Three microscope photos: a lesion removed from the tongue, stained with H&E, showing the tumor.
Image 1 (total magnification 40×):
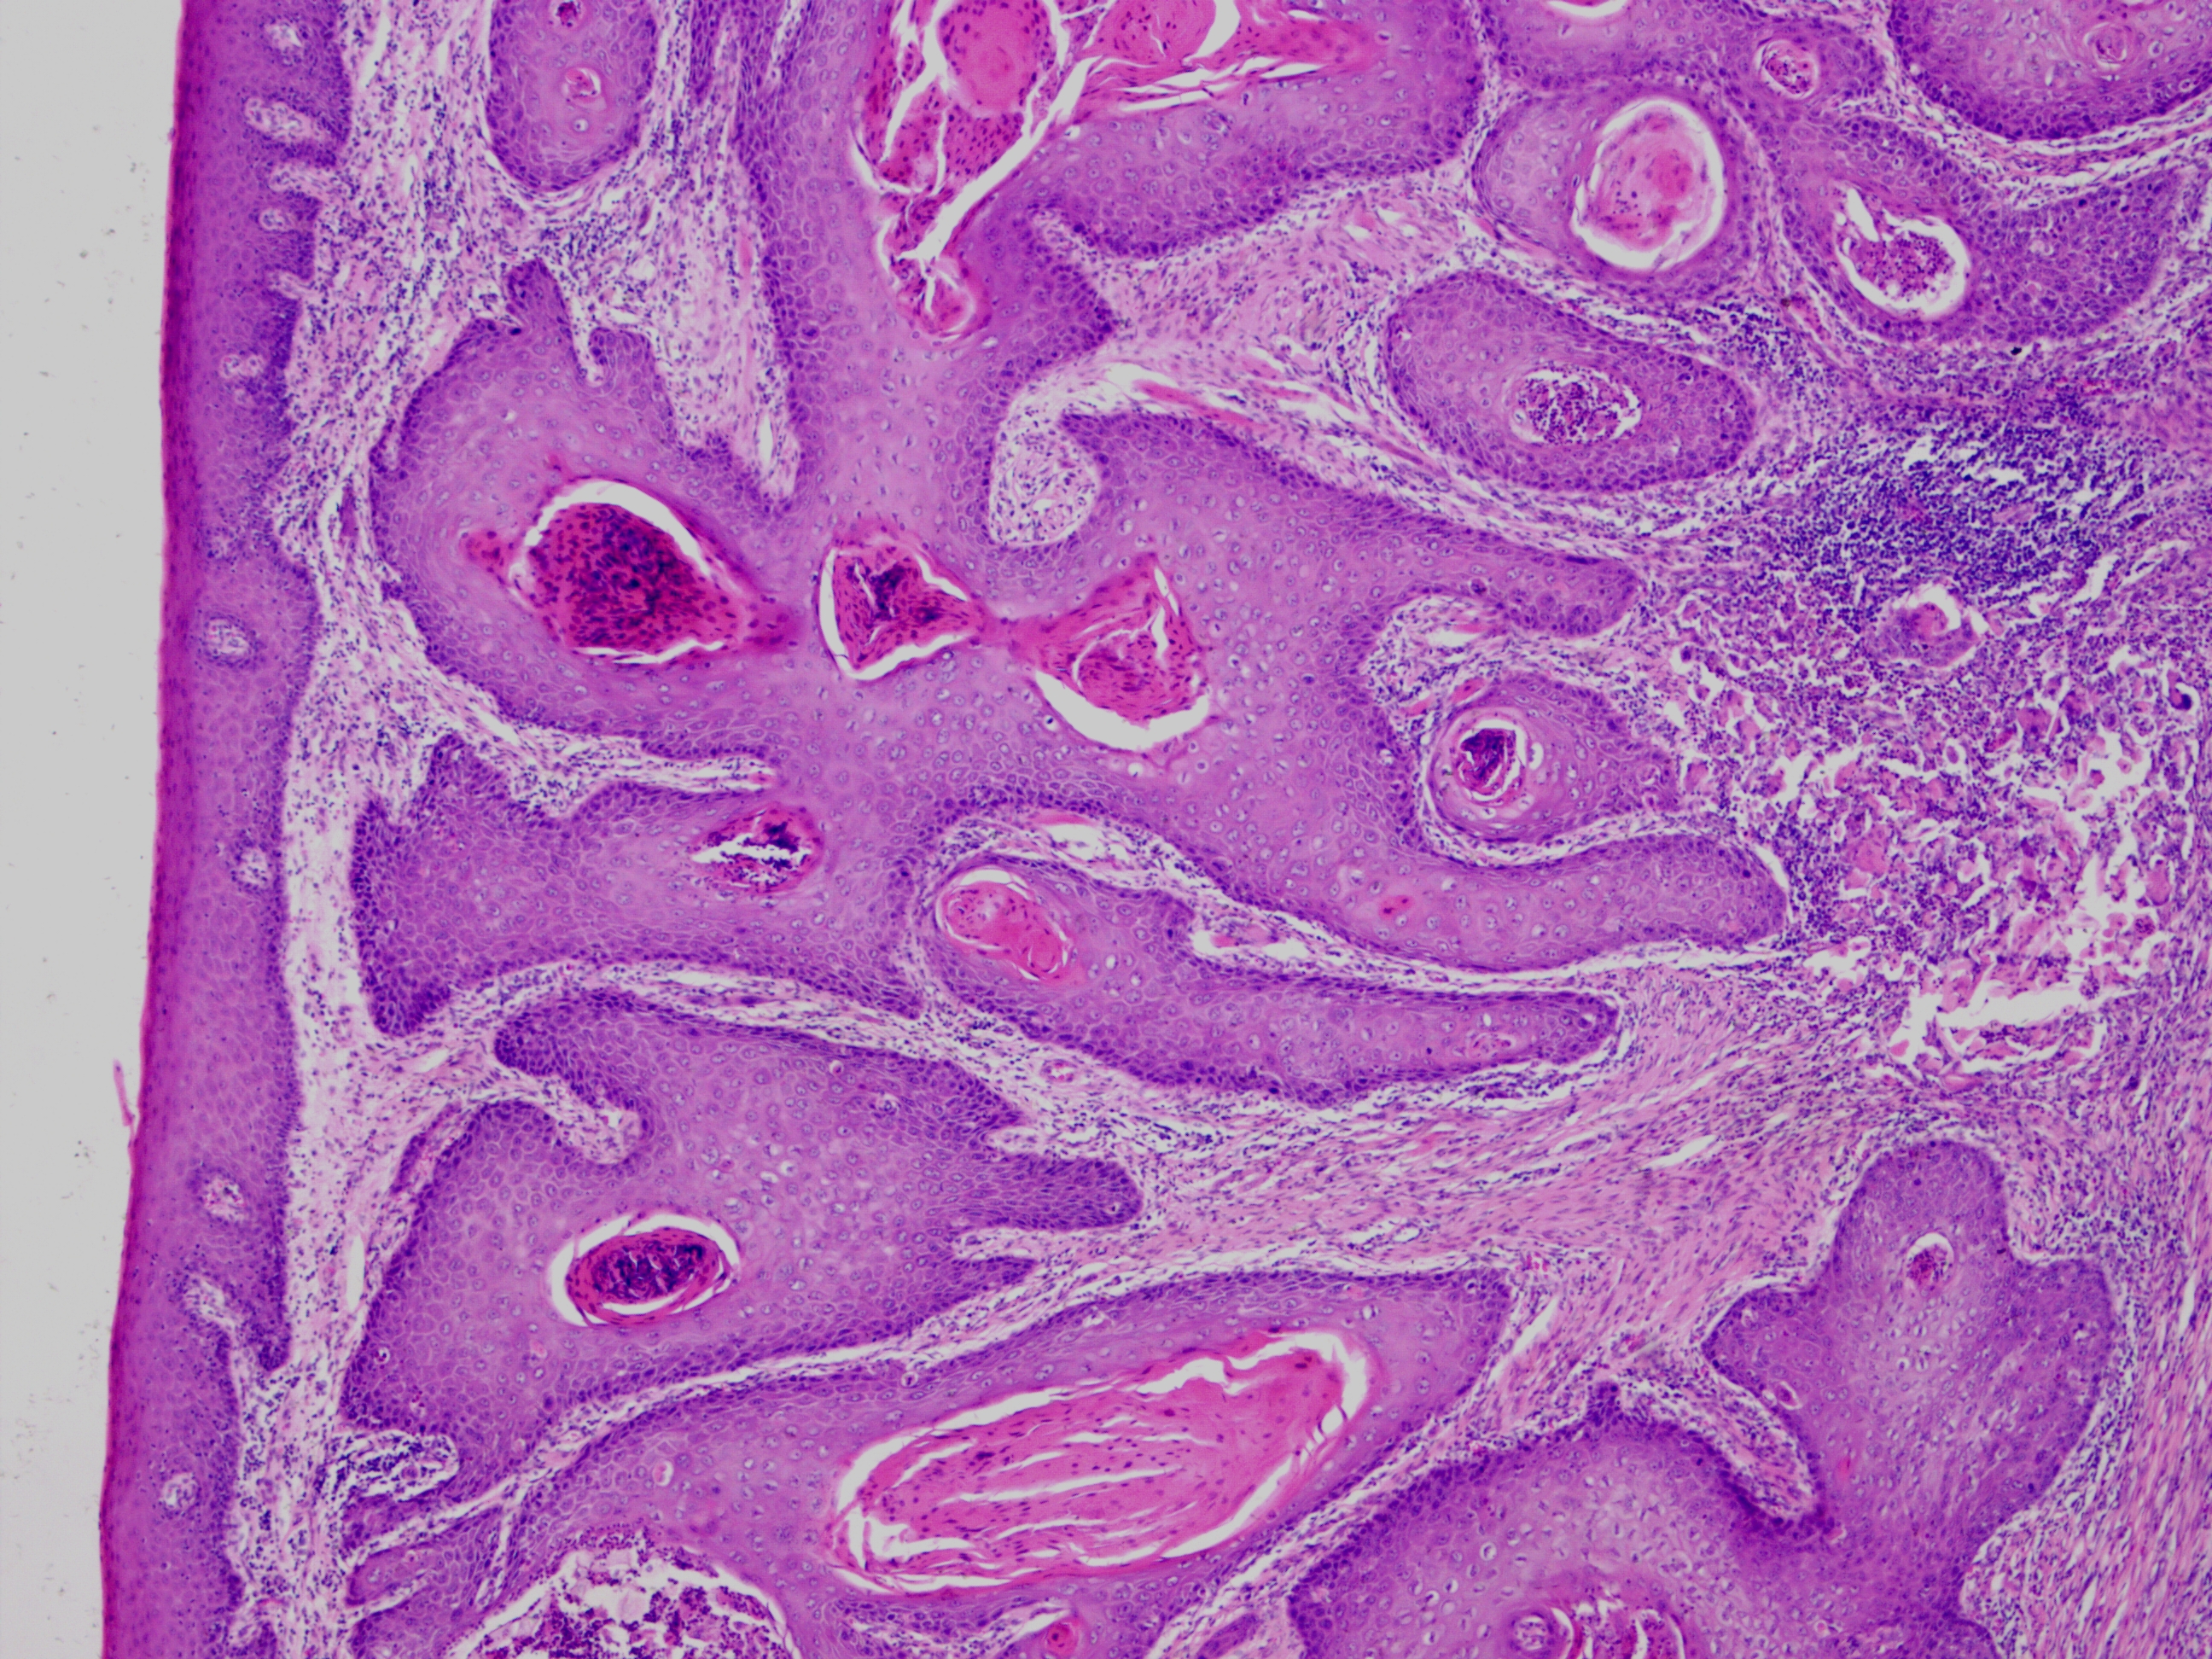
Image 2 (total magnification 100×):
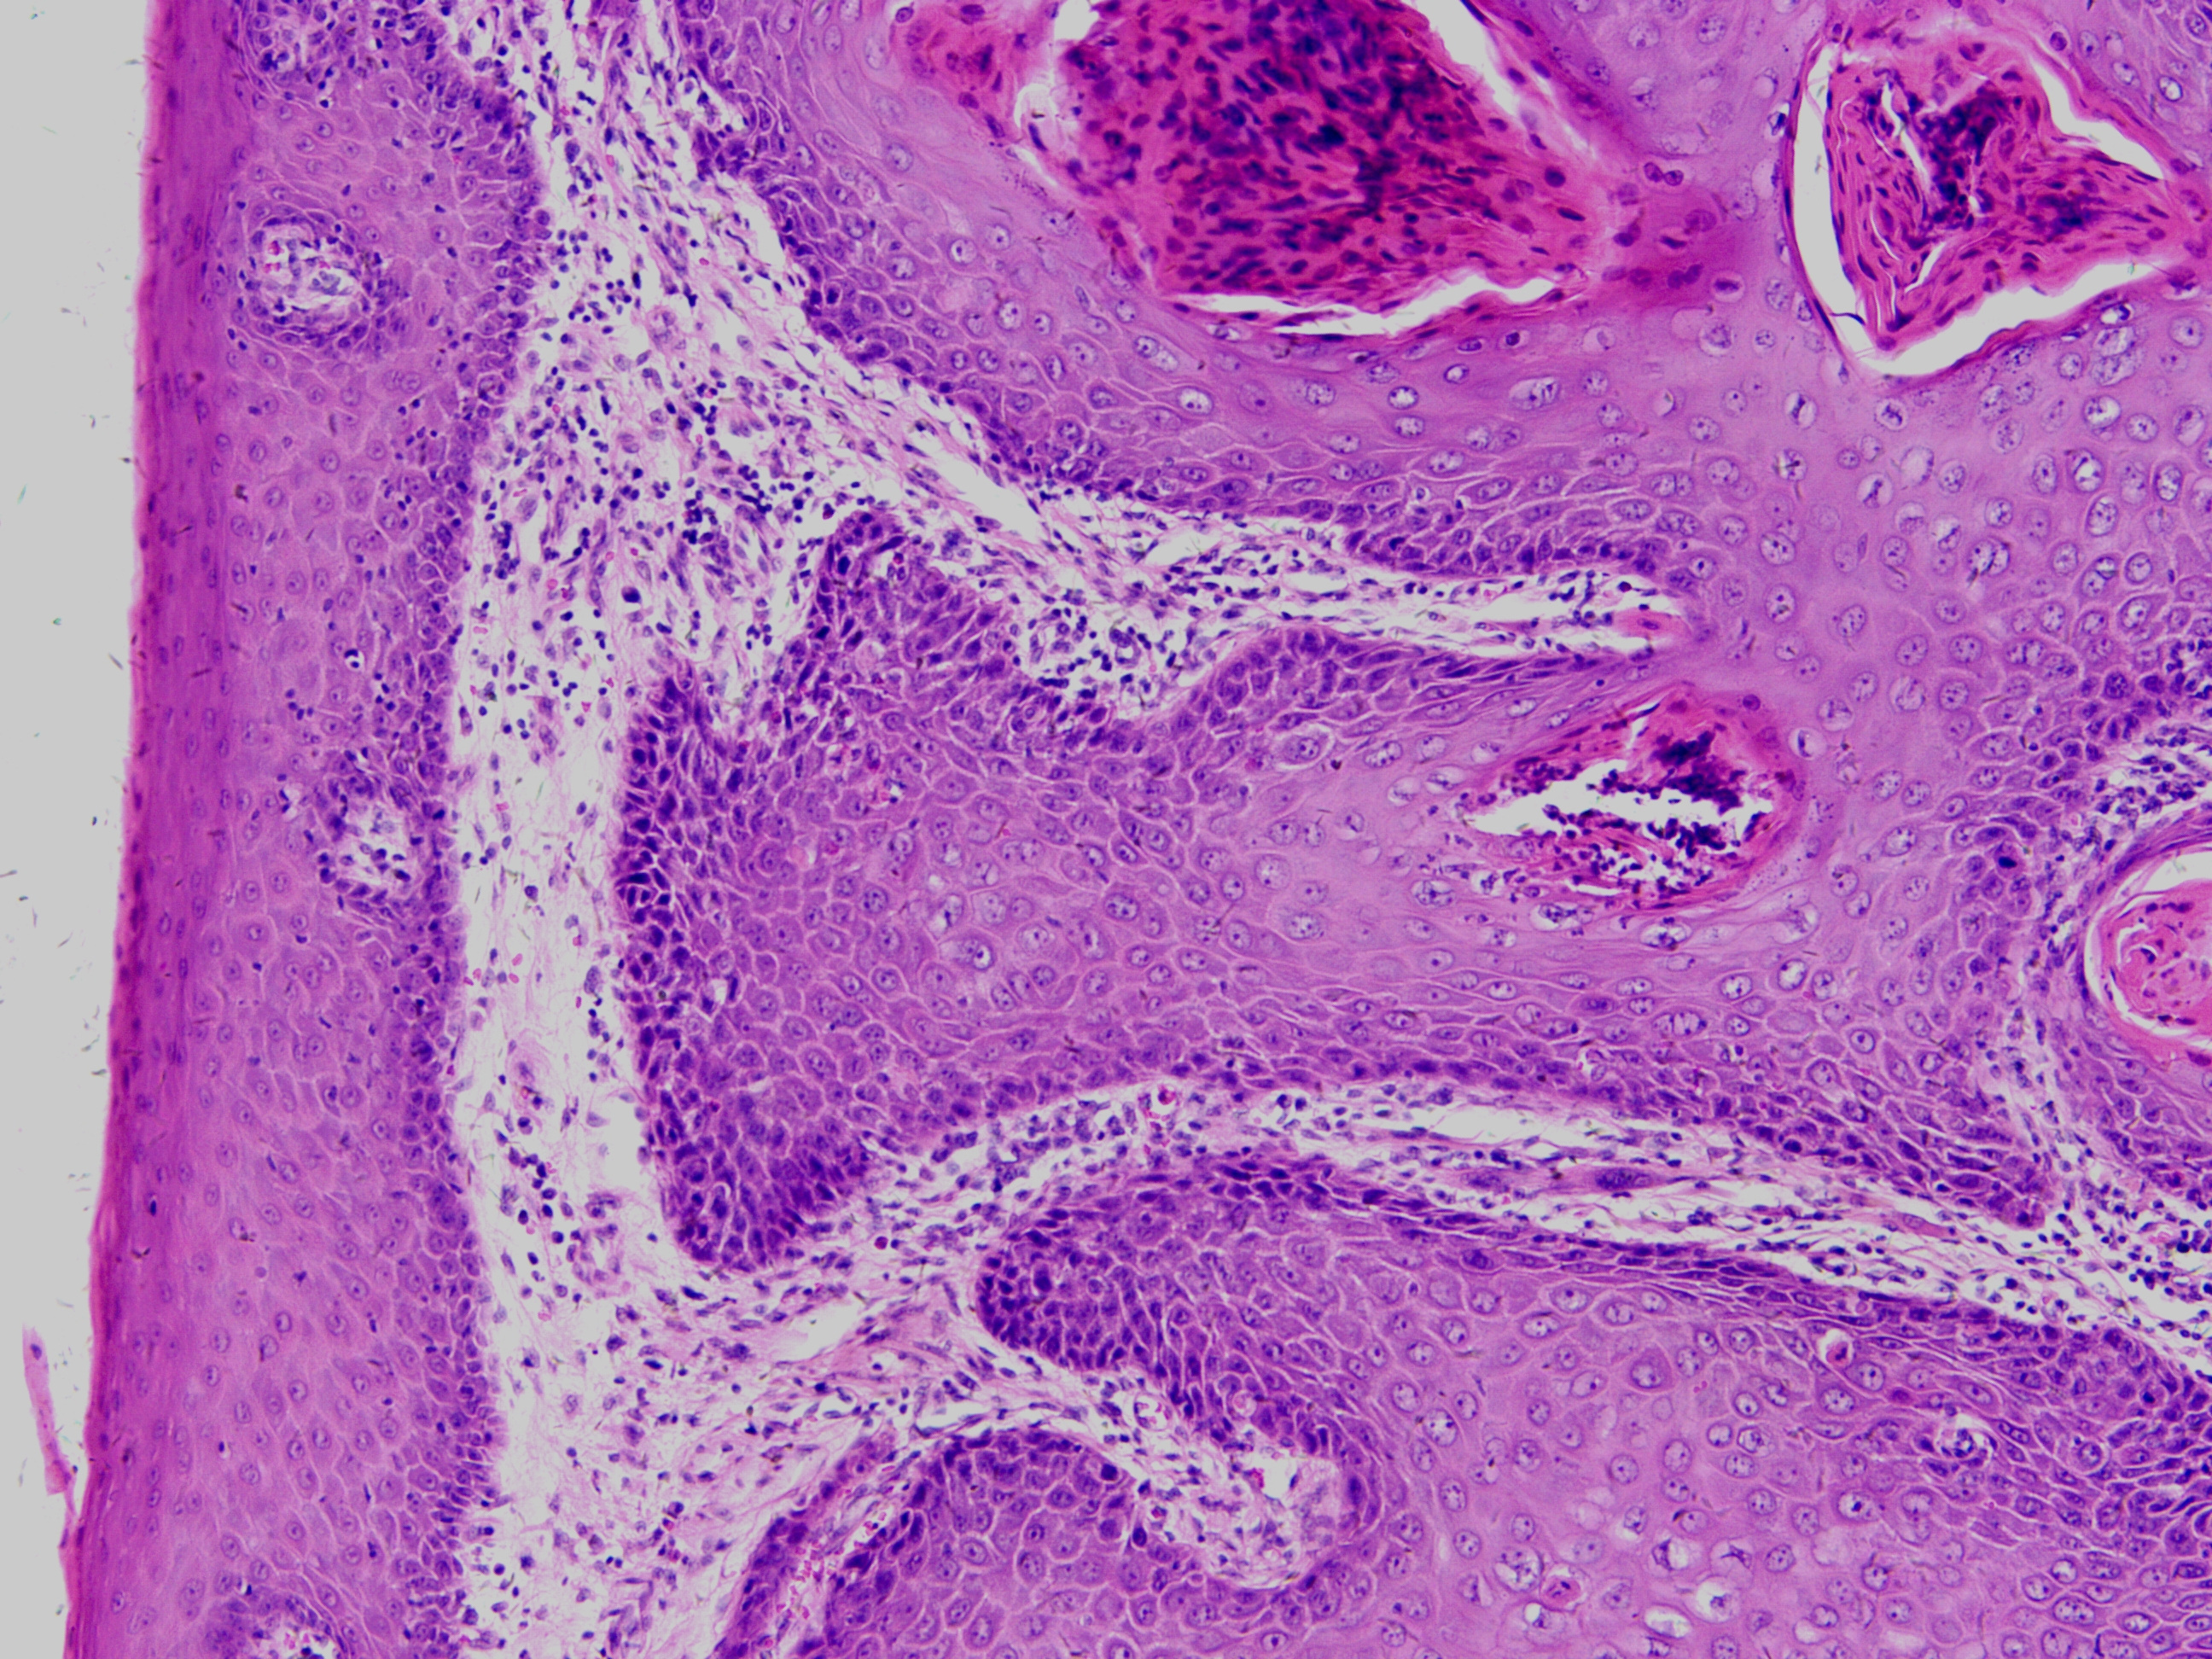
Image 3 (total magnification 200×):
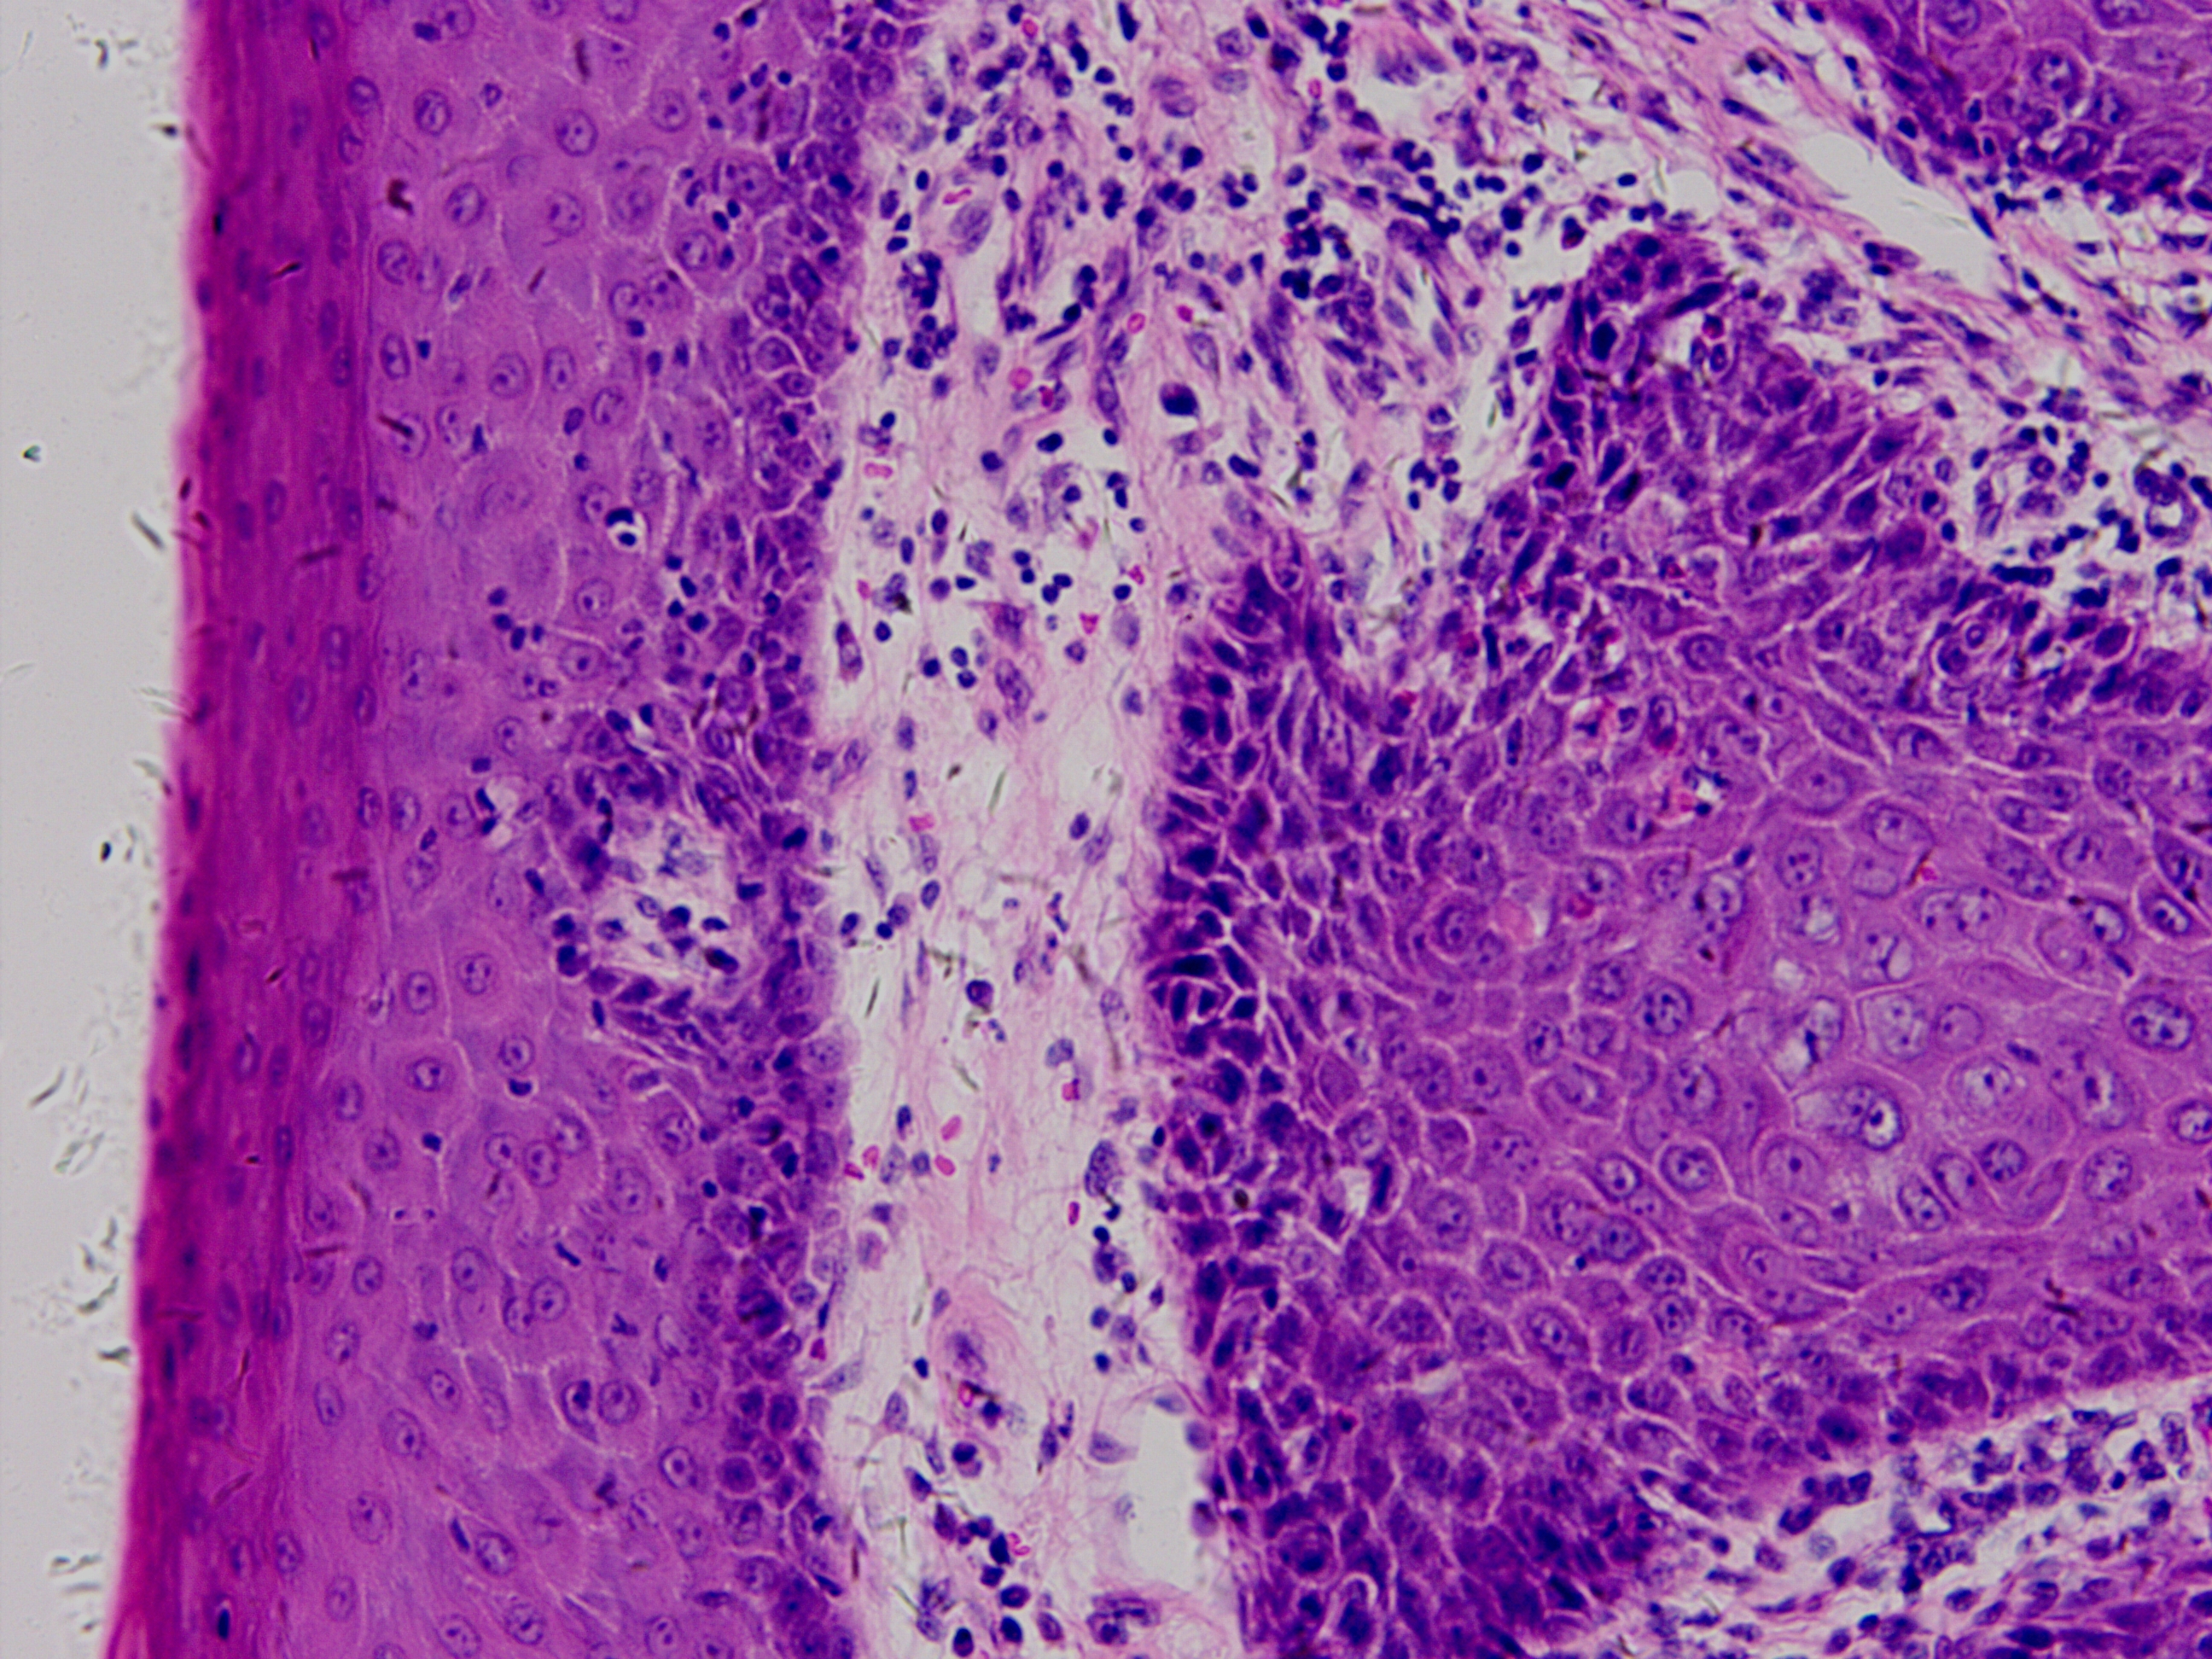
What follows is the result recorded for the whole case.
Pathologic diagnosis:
Moderately differentiated squamous cell carcinoma (G2).